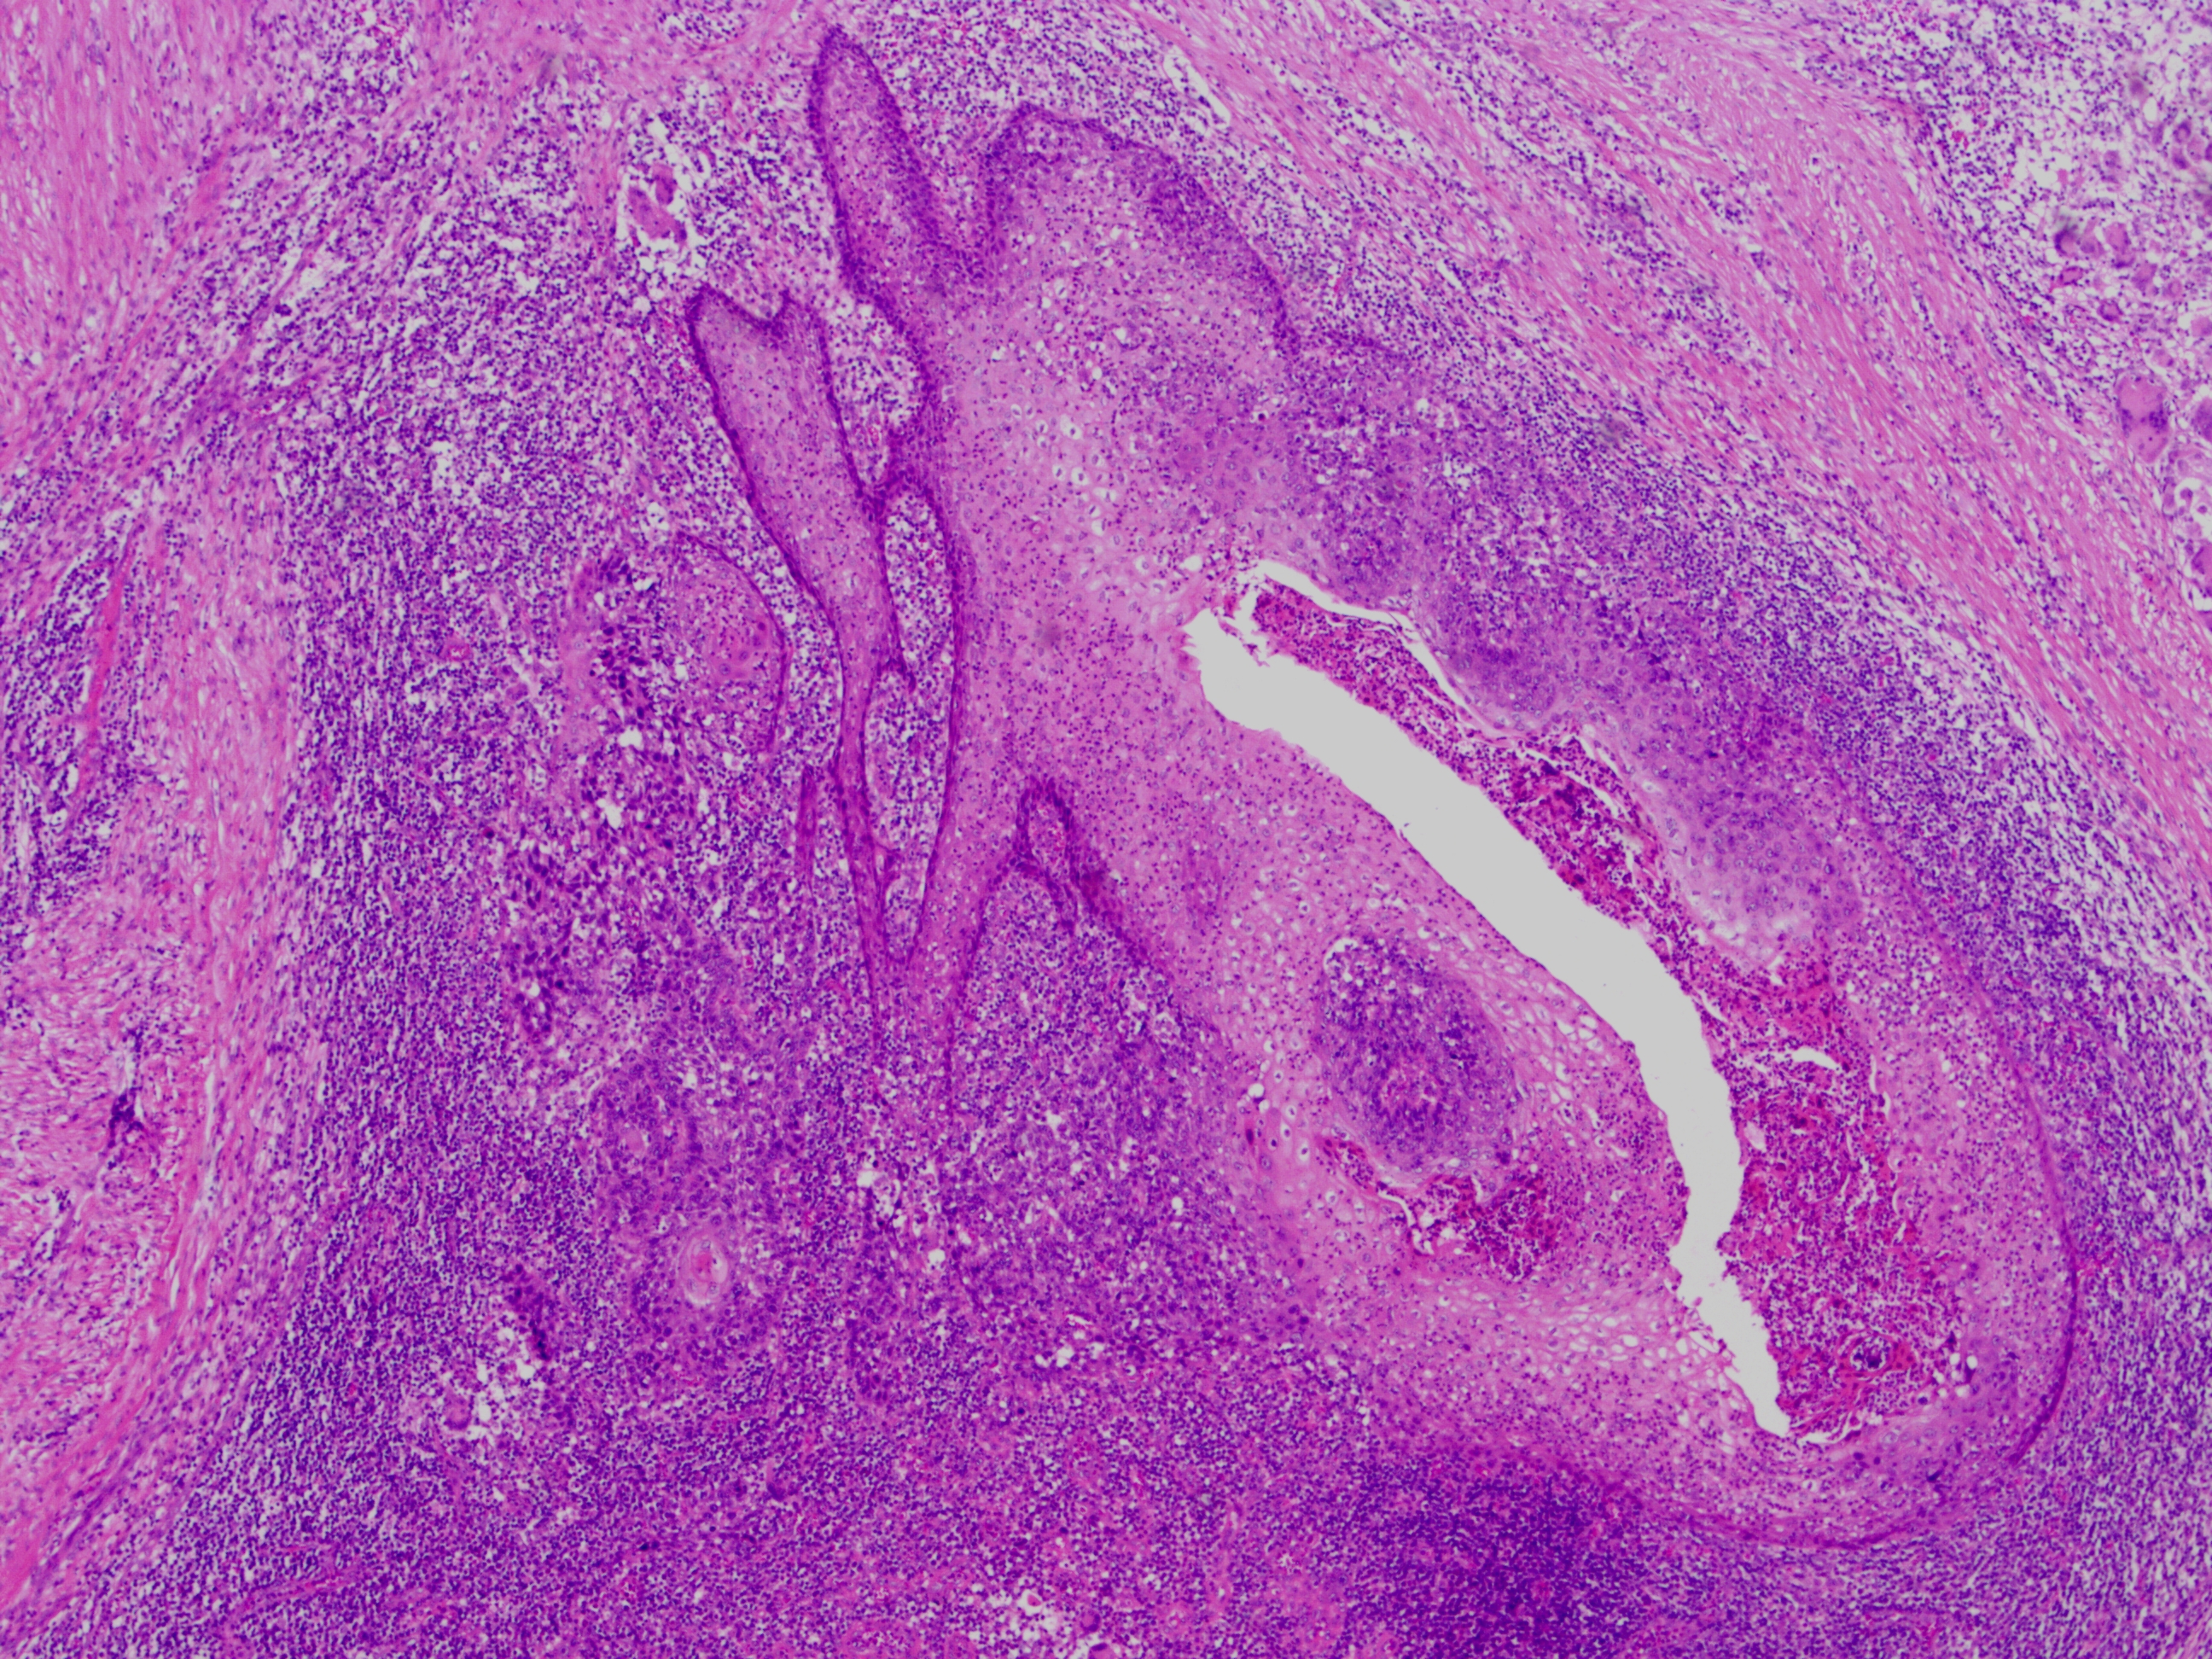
Figure 1. H&E, 4× objective.
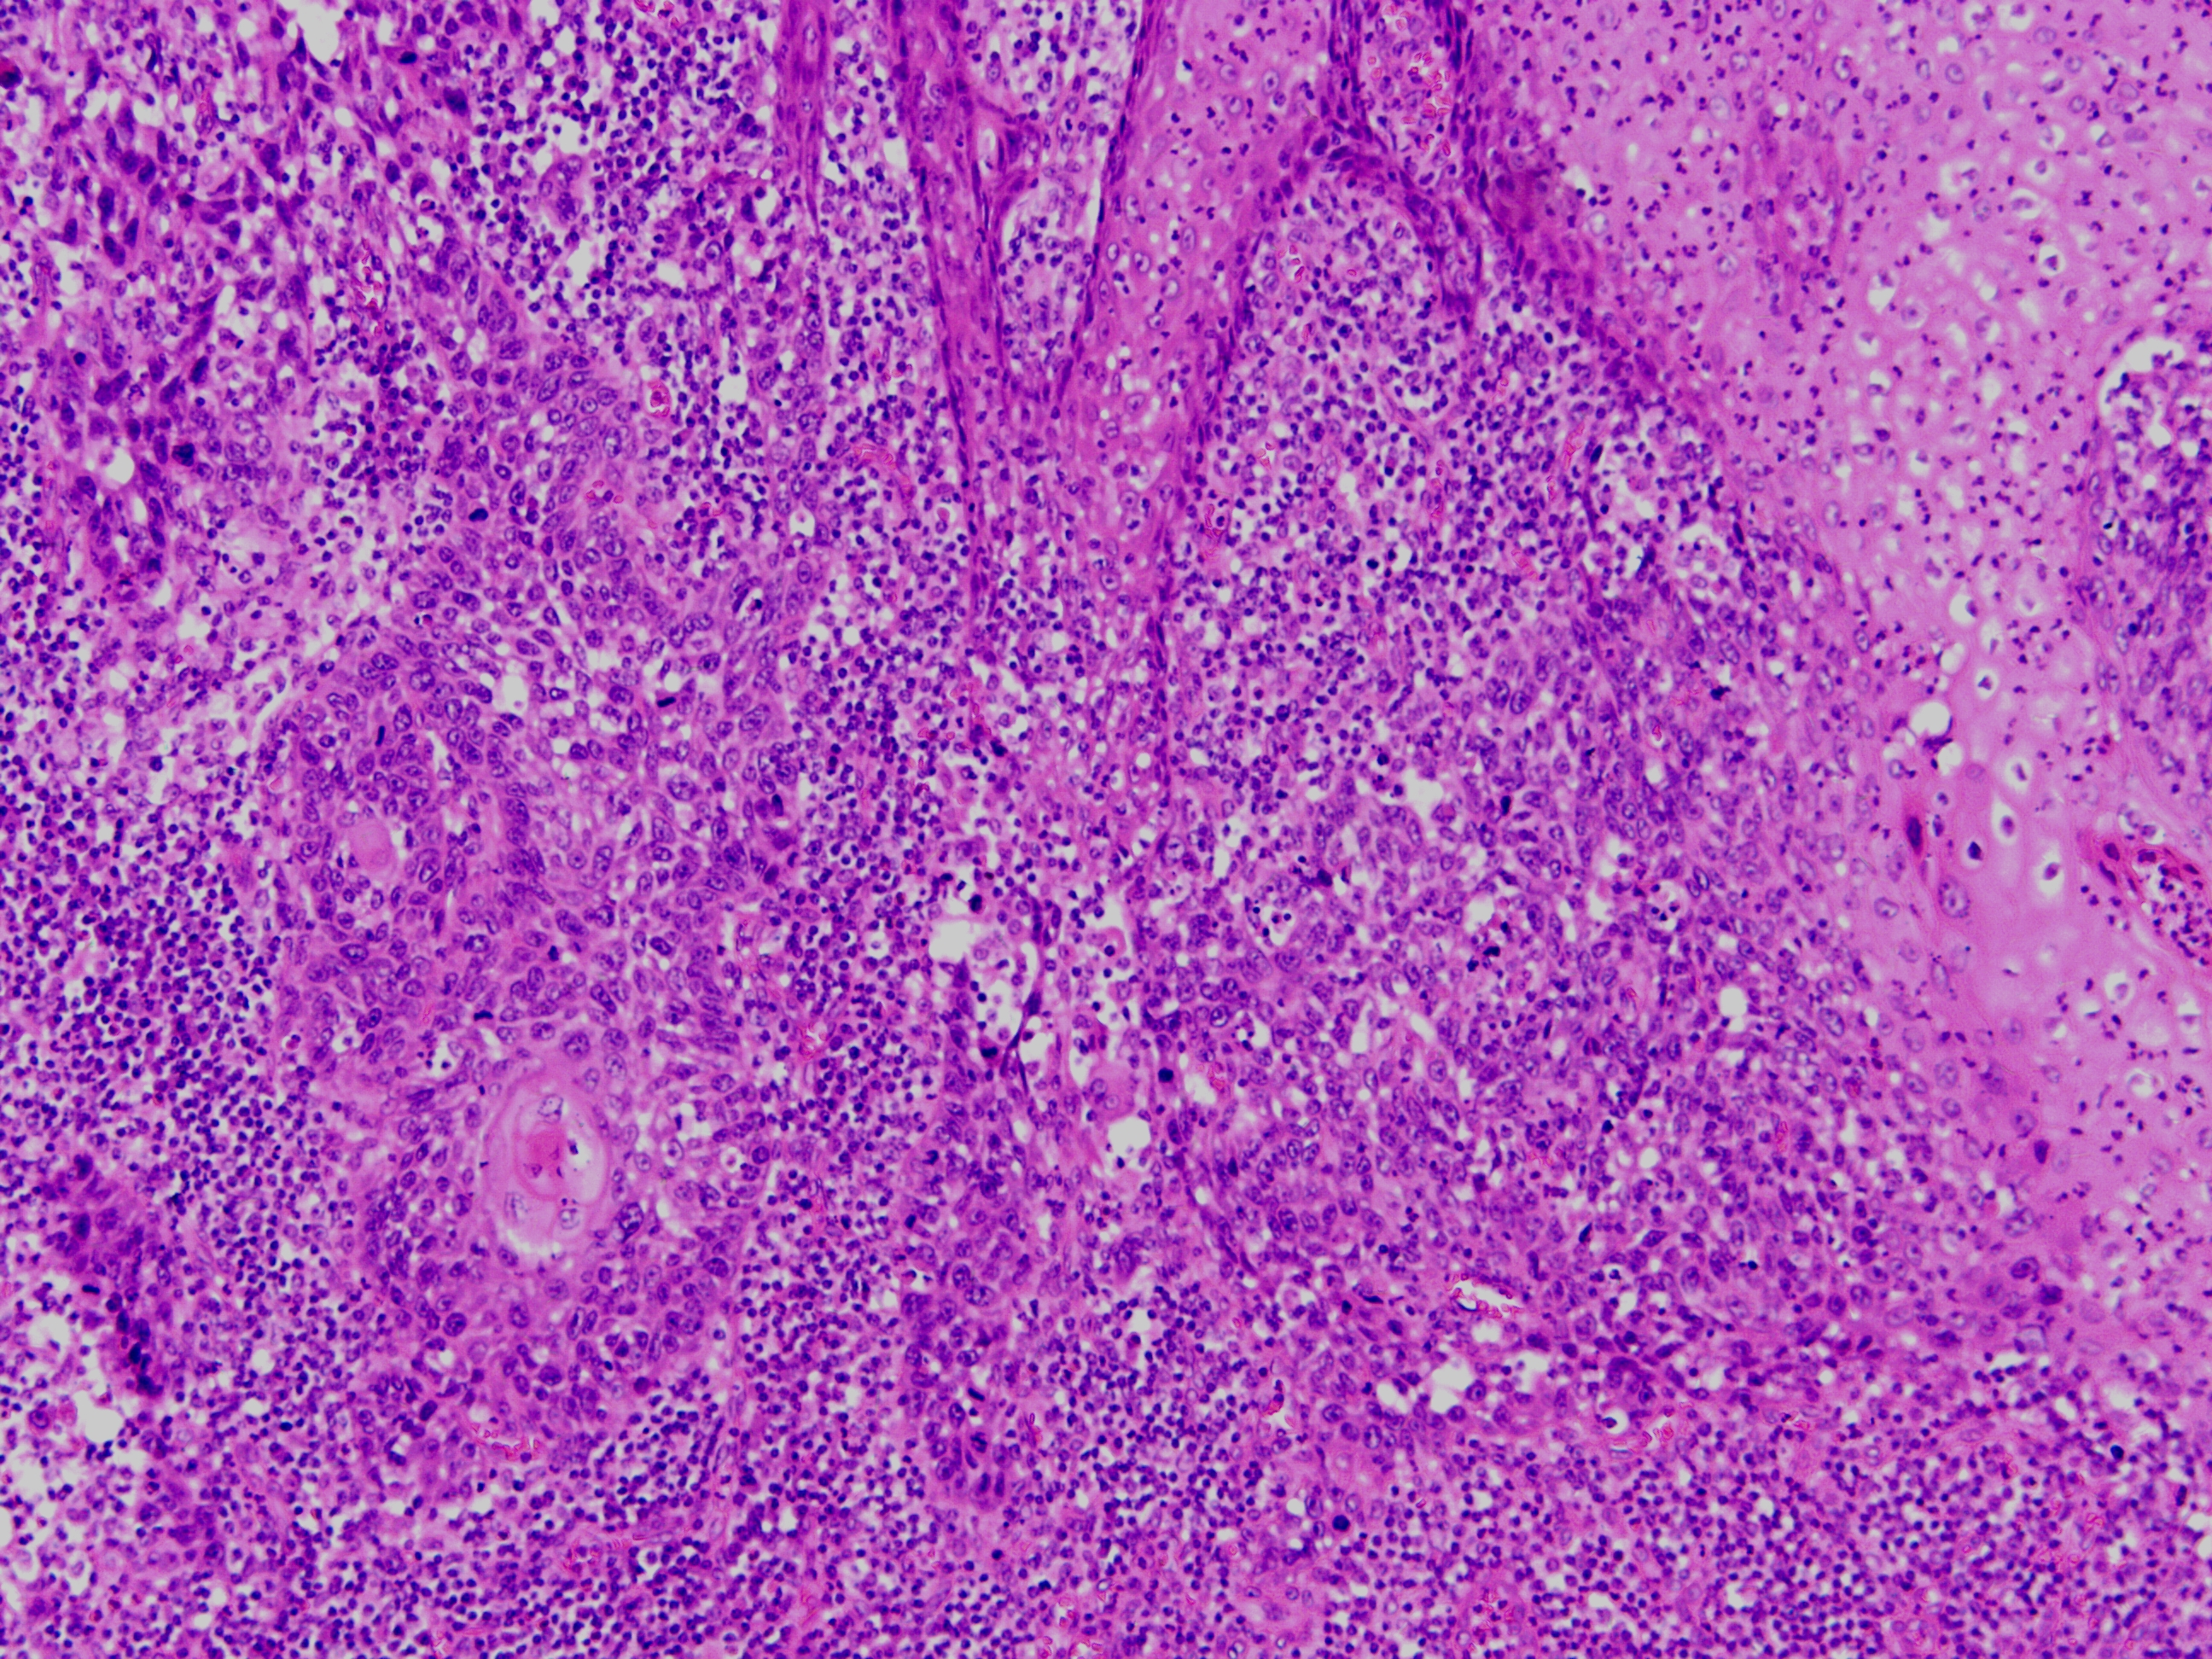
Figure 2. H&E, 10× objective.
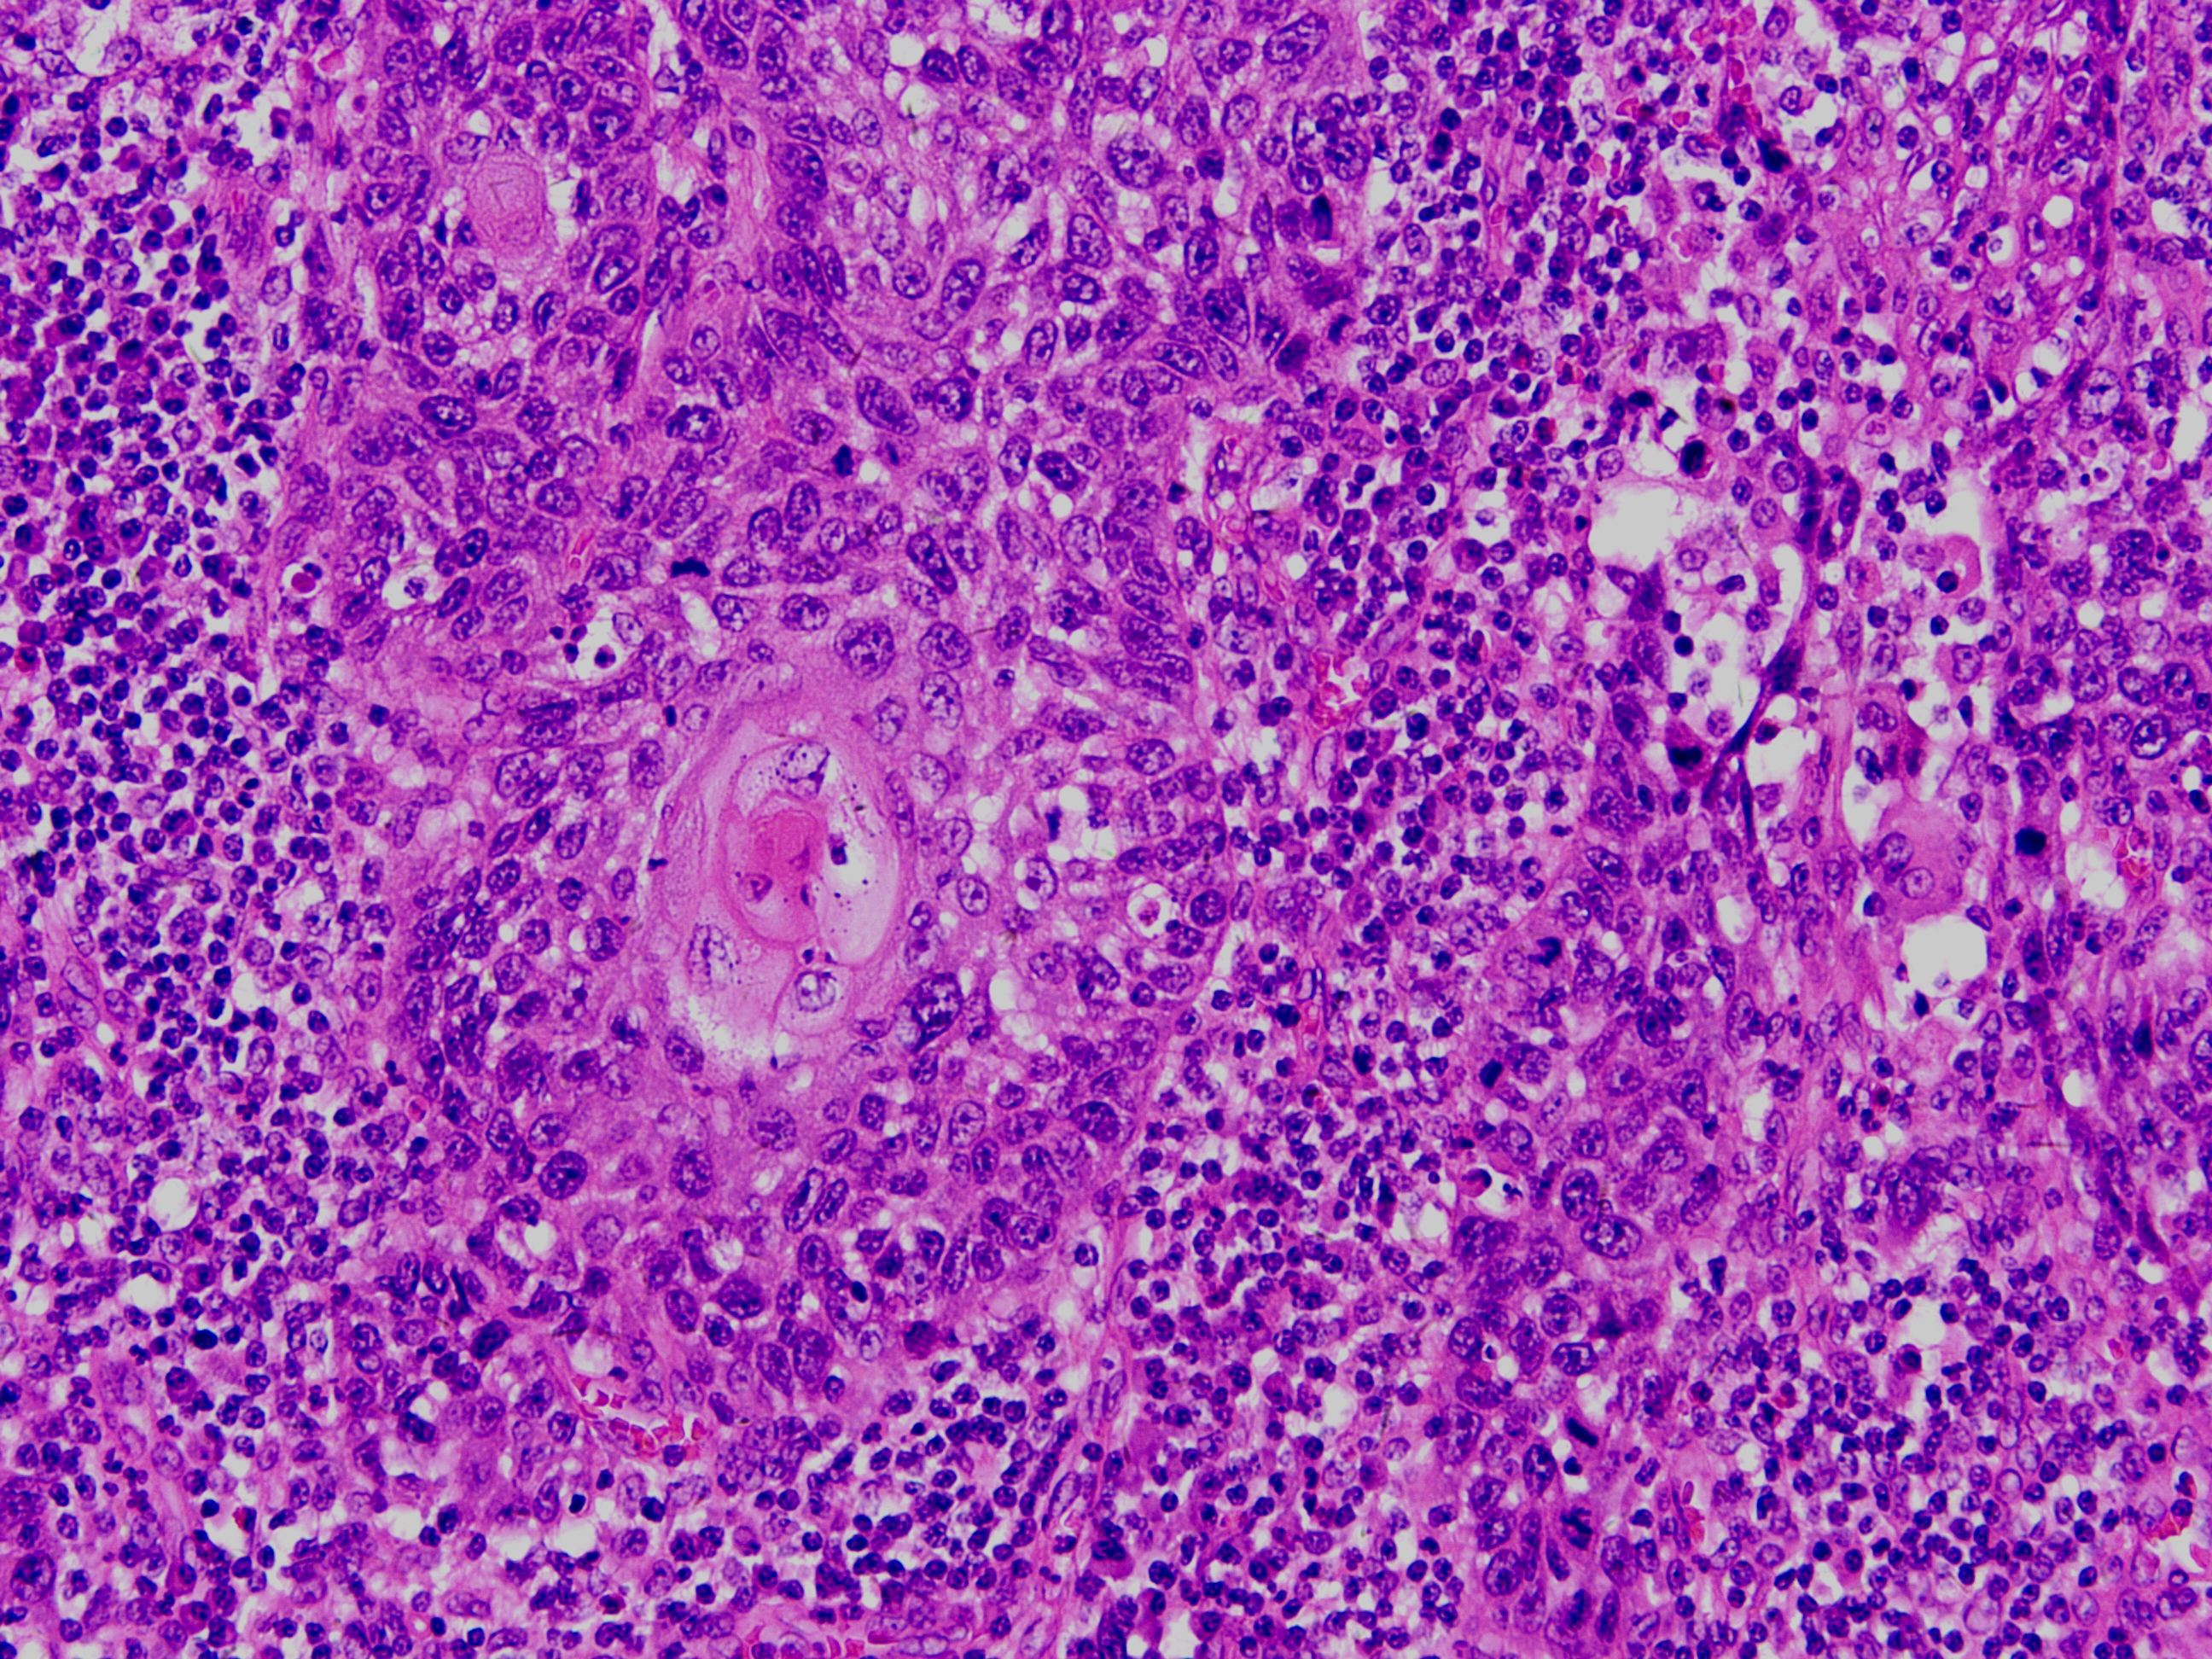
Figure 3. H&E, 20× objective.
Hematoxylin and eosin section from the gingiva or jaw, with the tumor photographed through the microscope.
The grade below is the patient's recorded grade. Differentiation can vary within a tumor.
The diagnosis is moderately differentiated squamous cell carcinoma (G2).